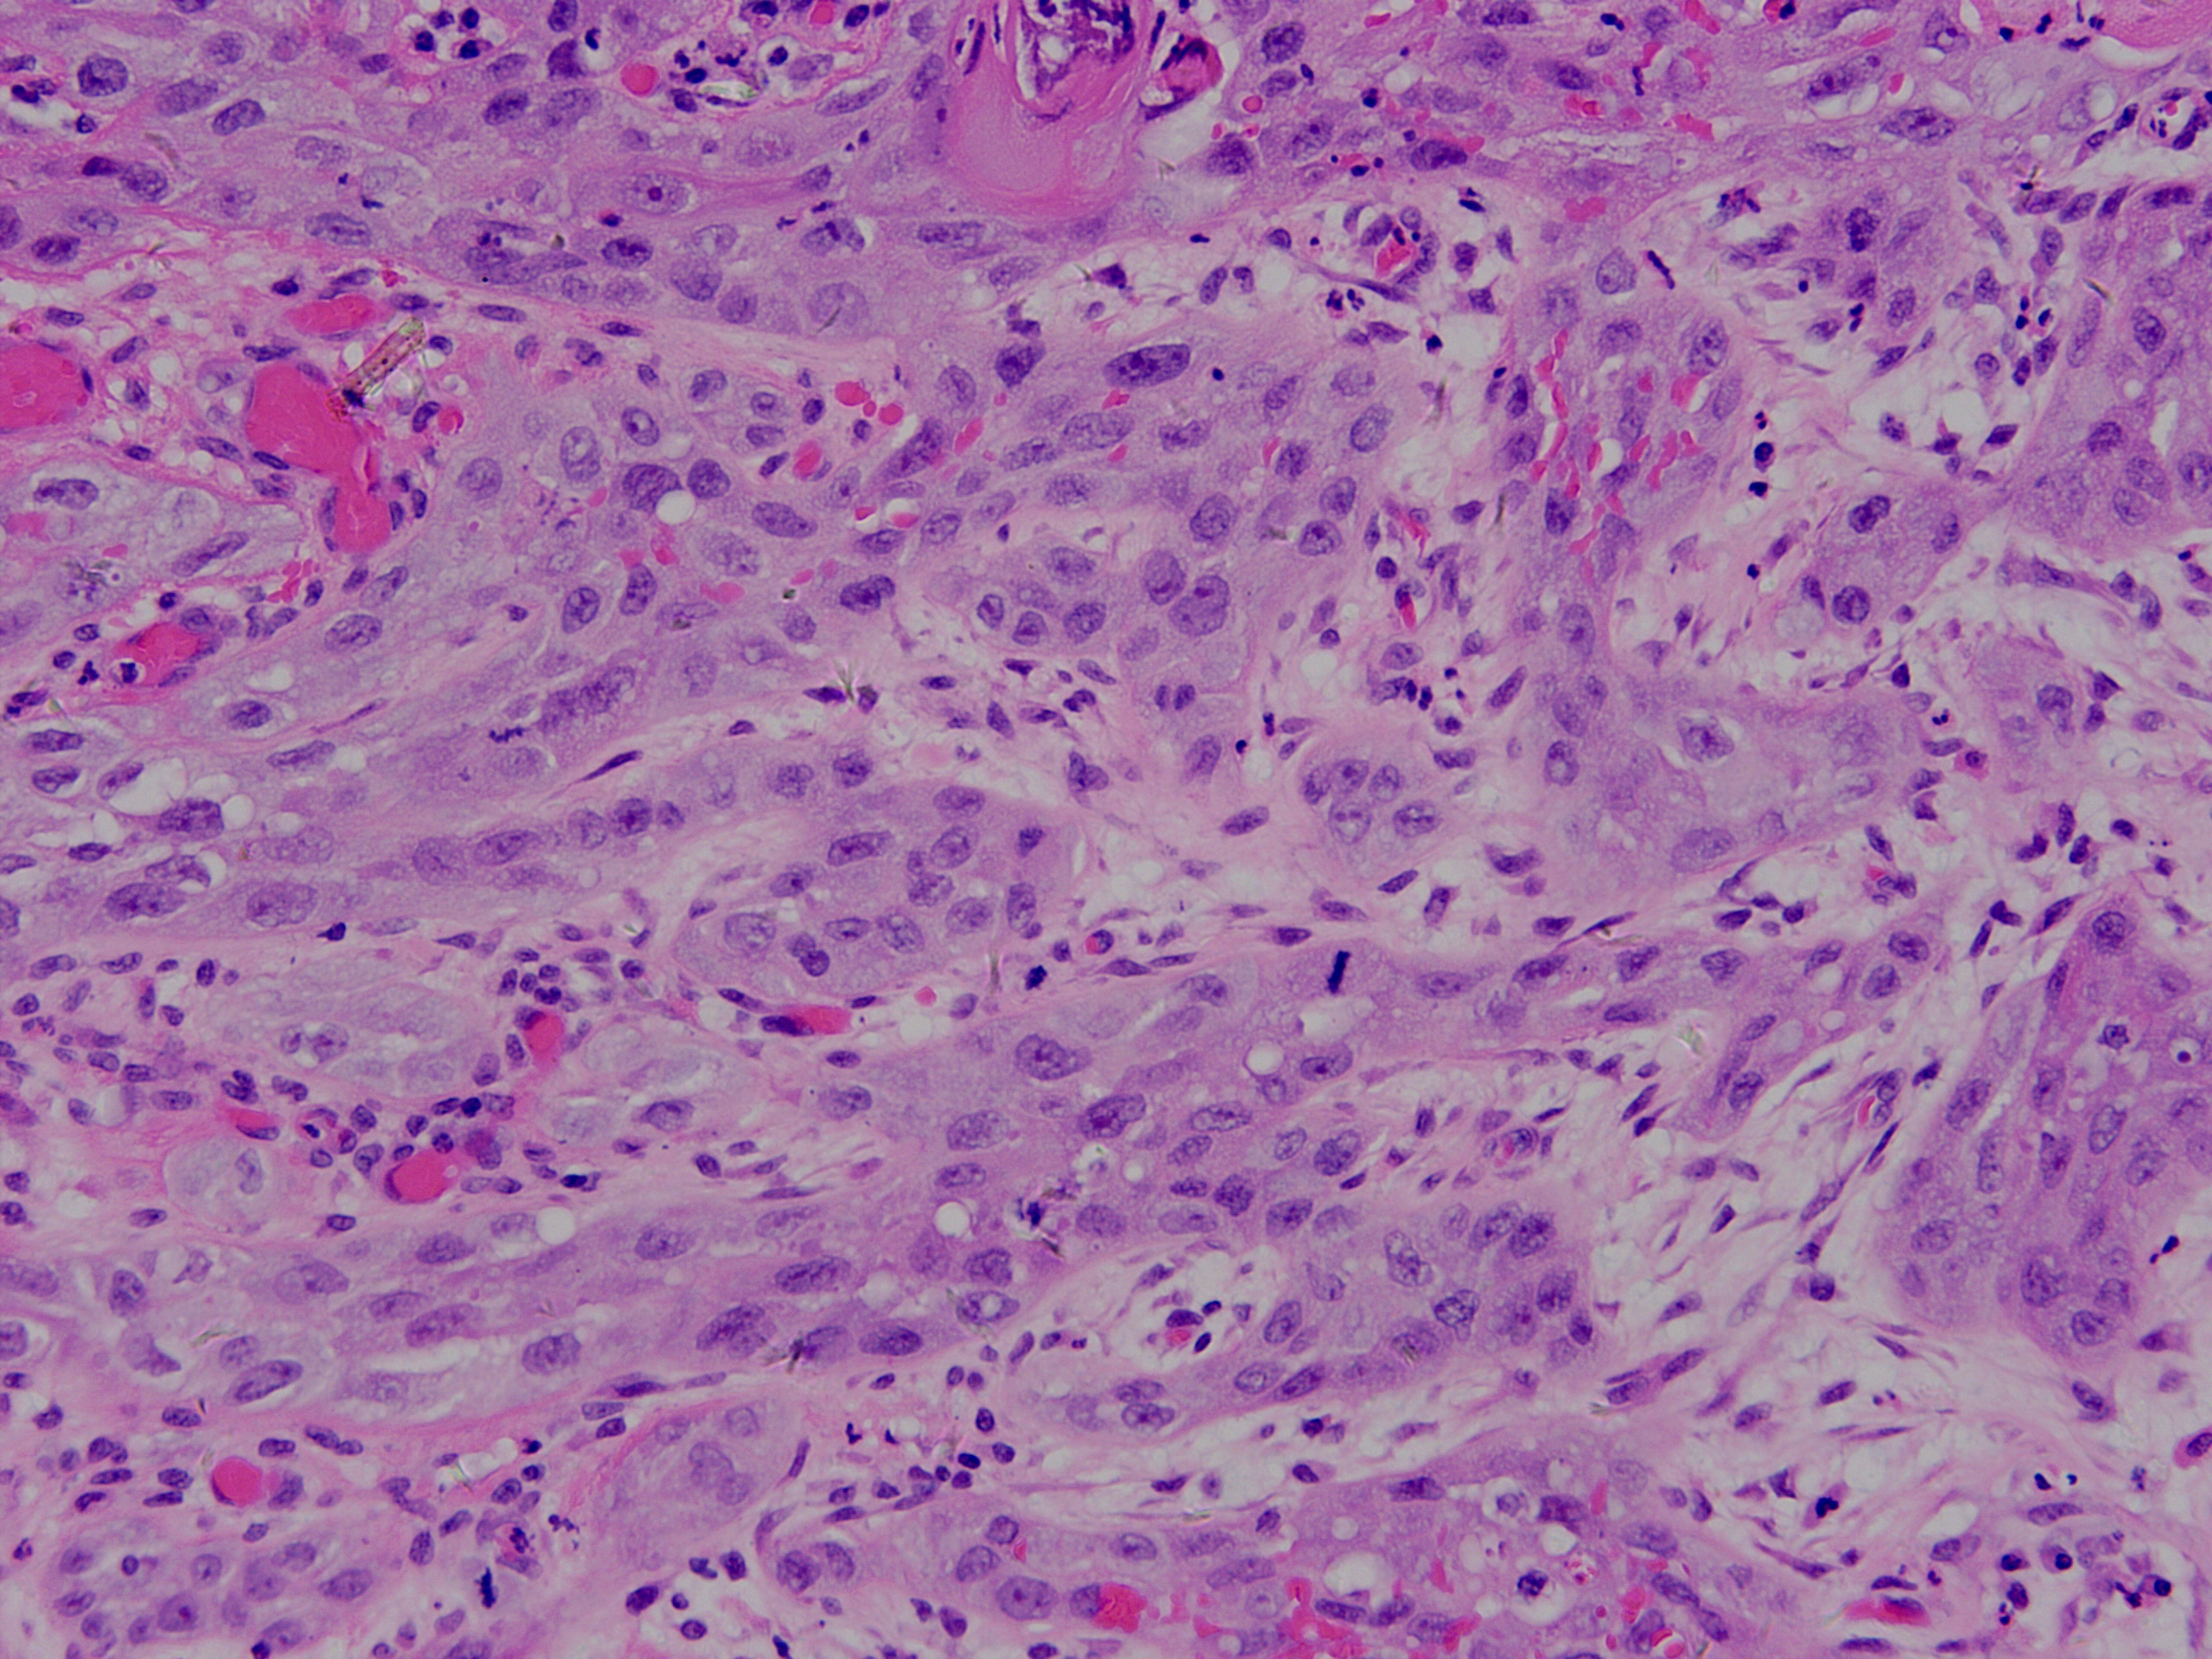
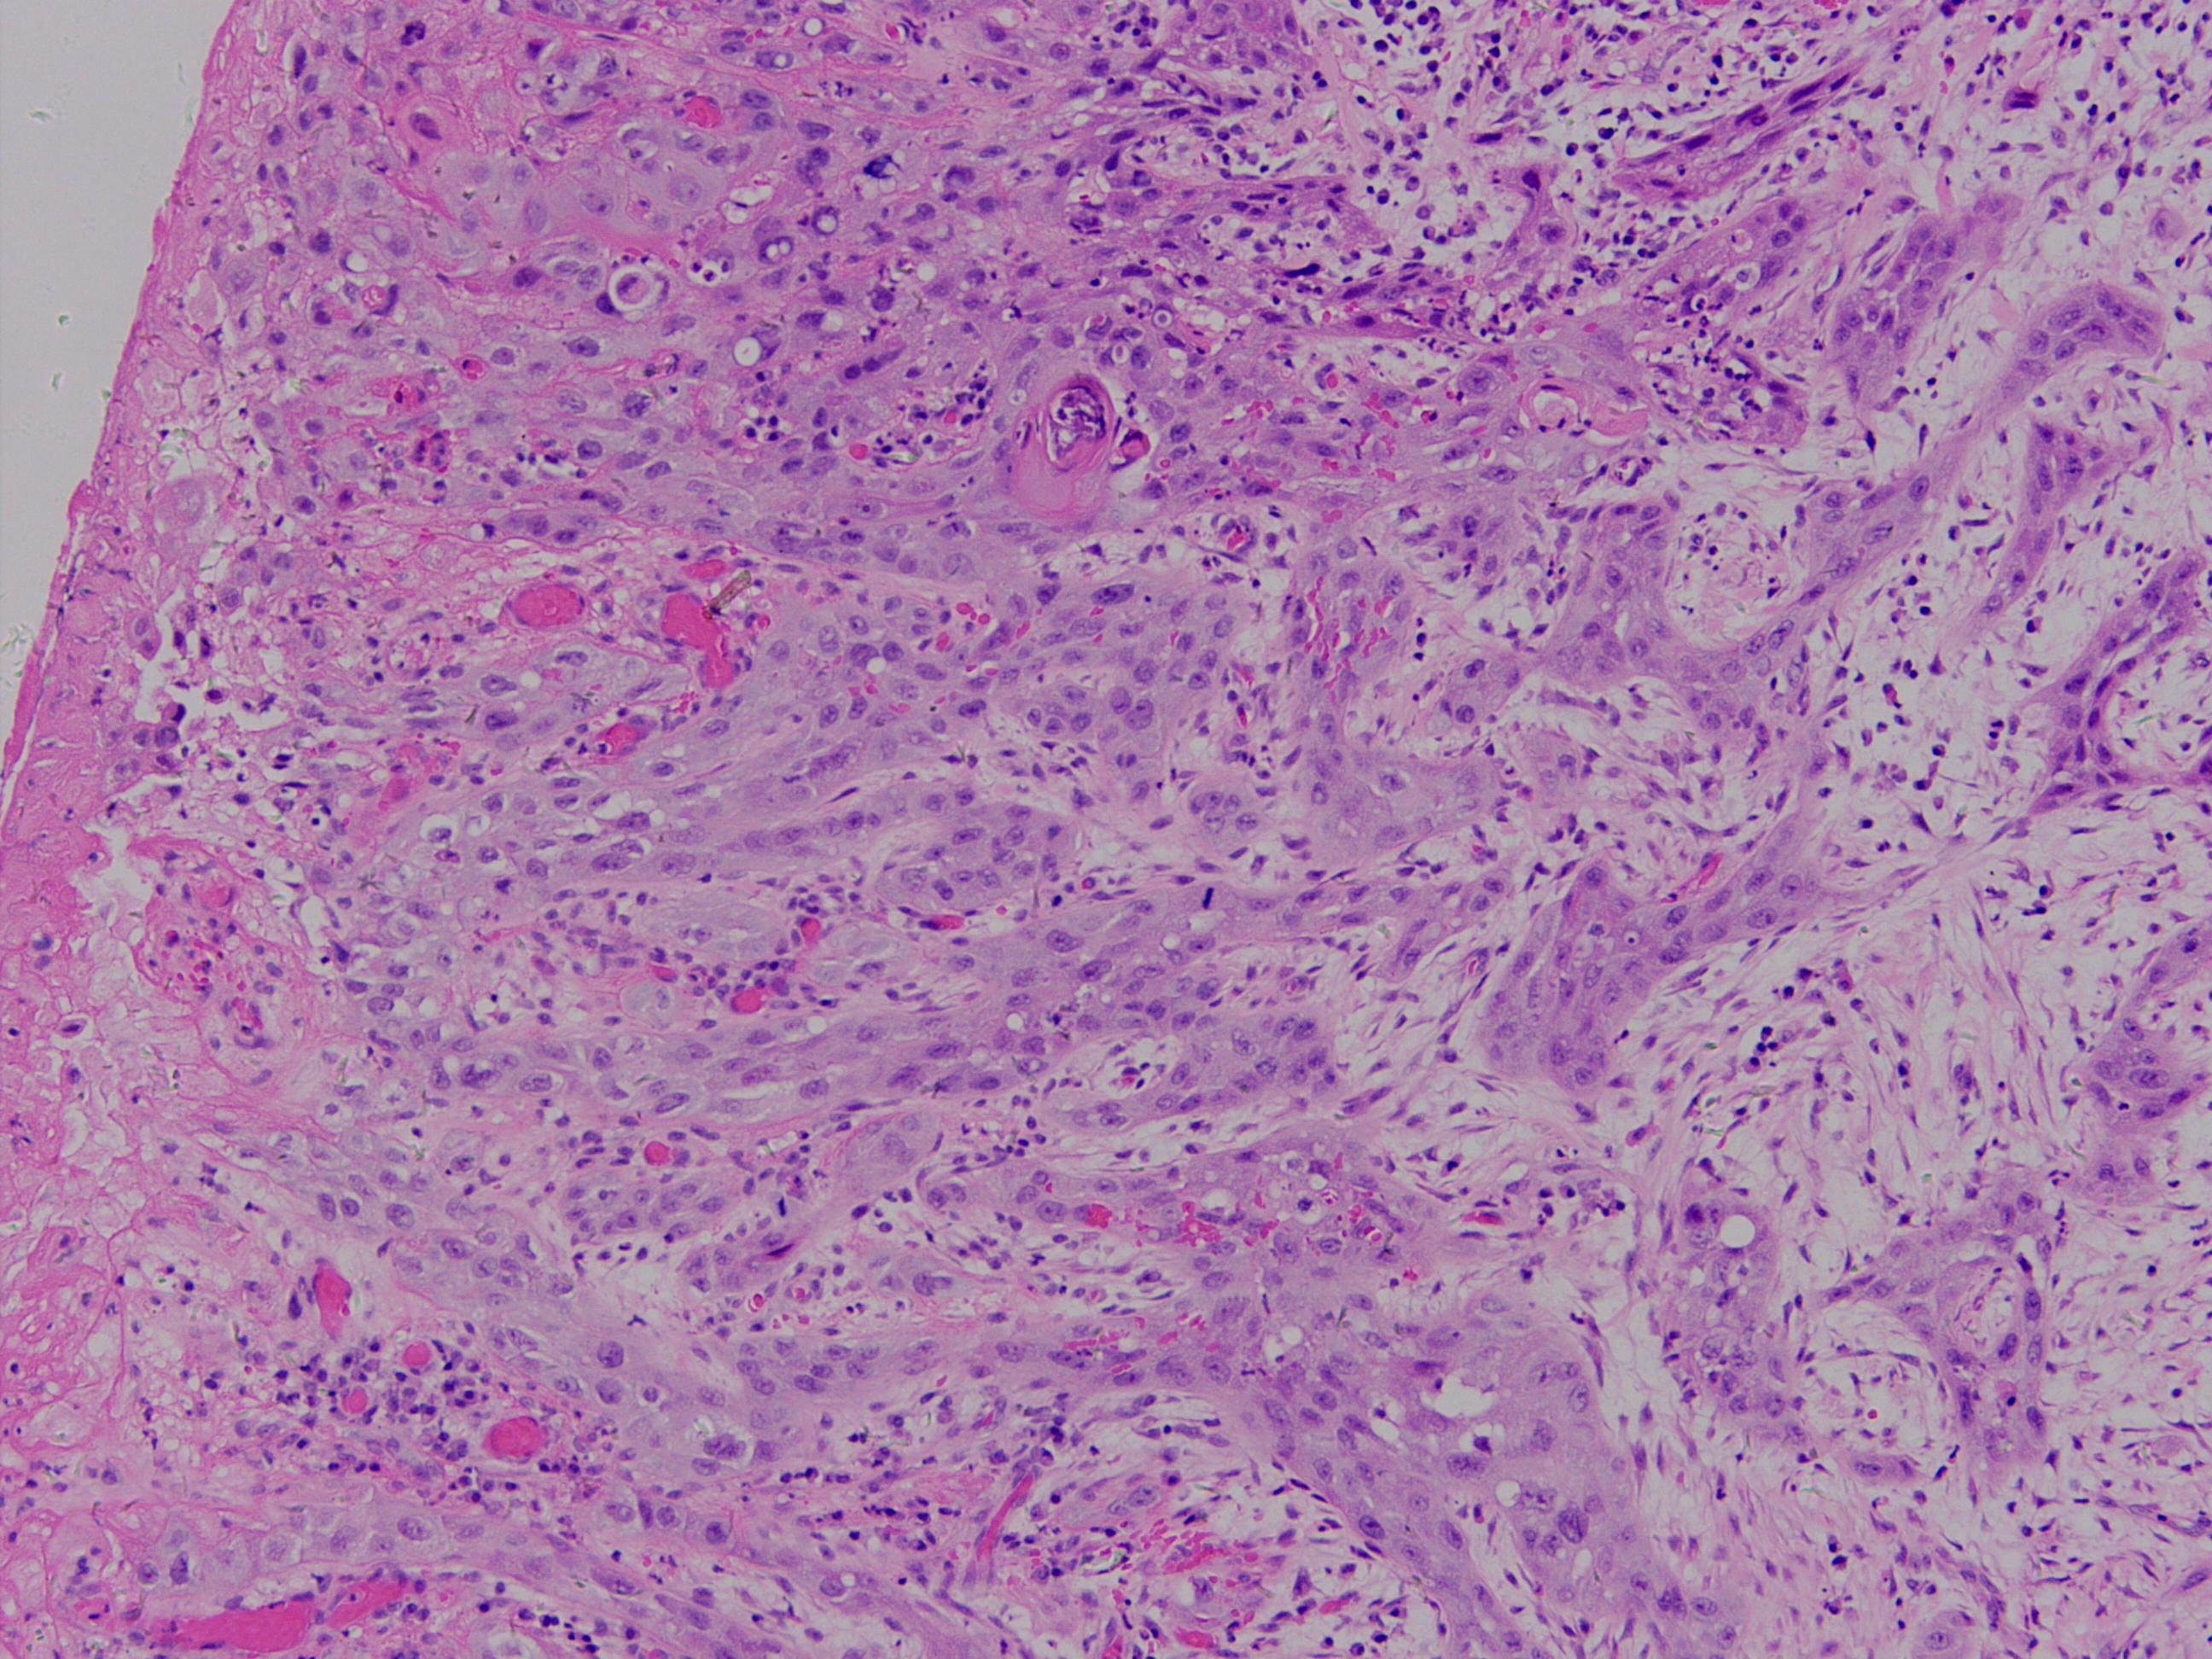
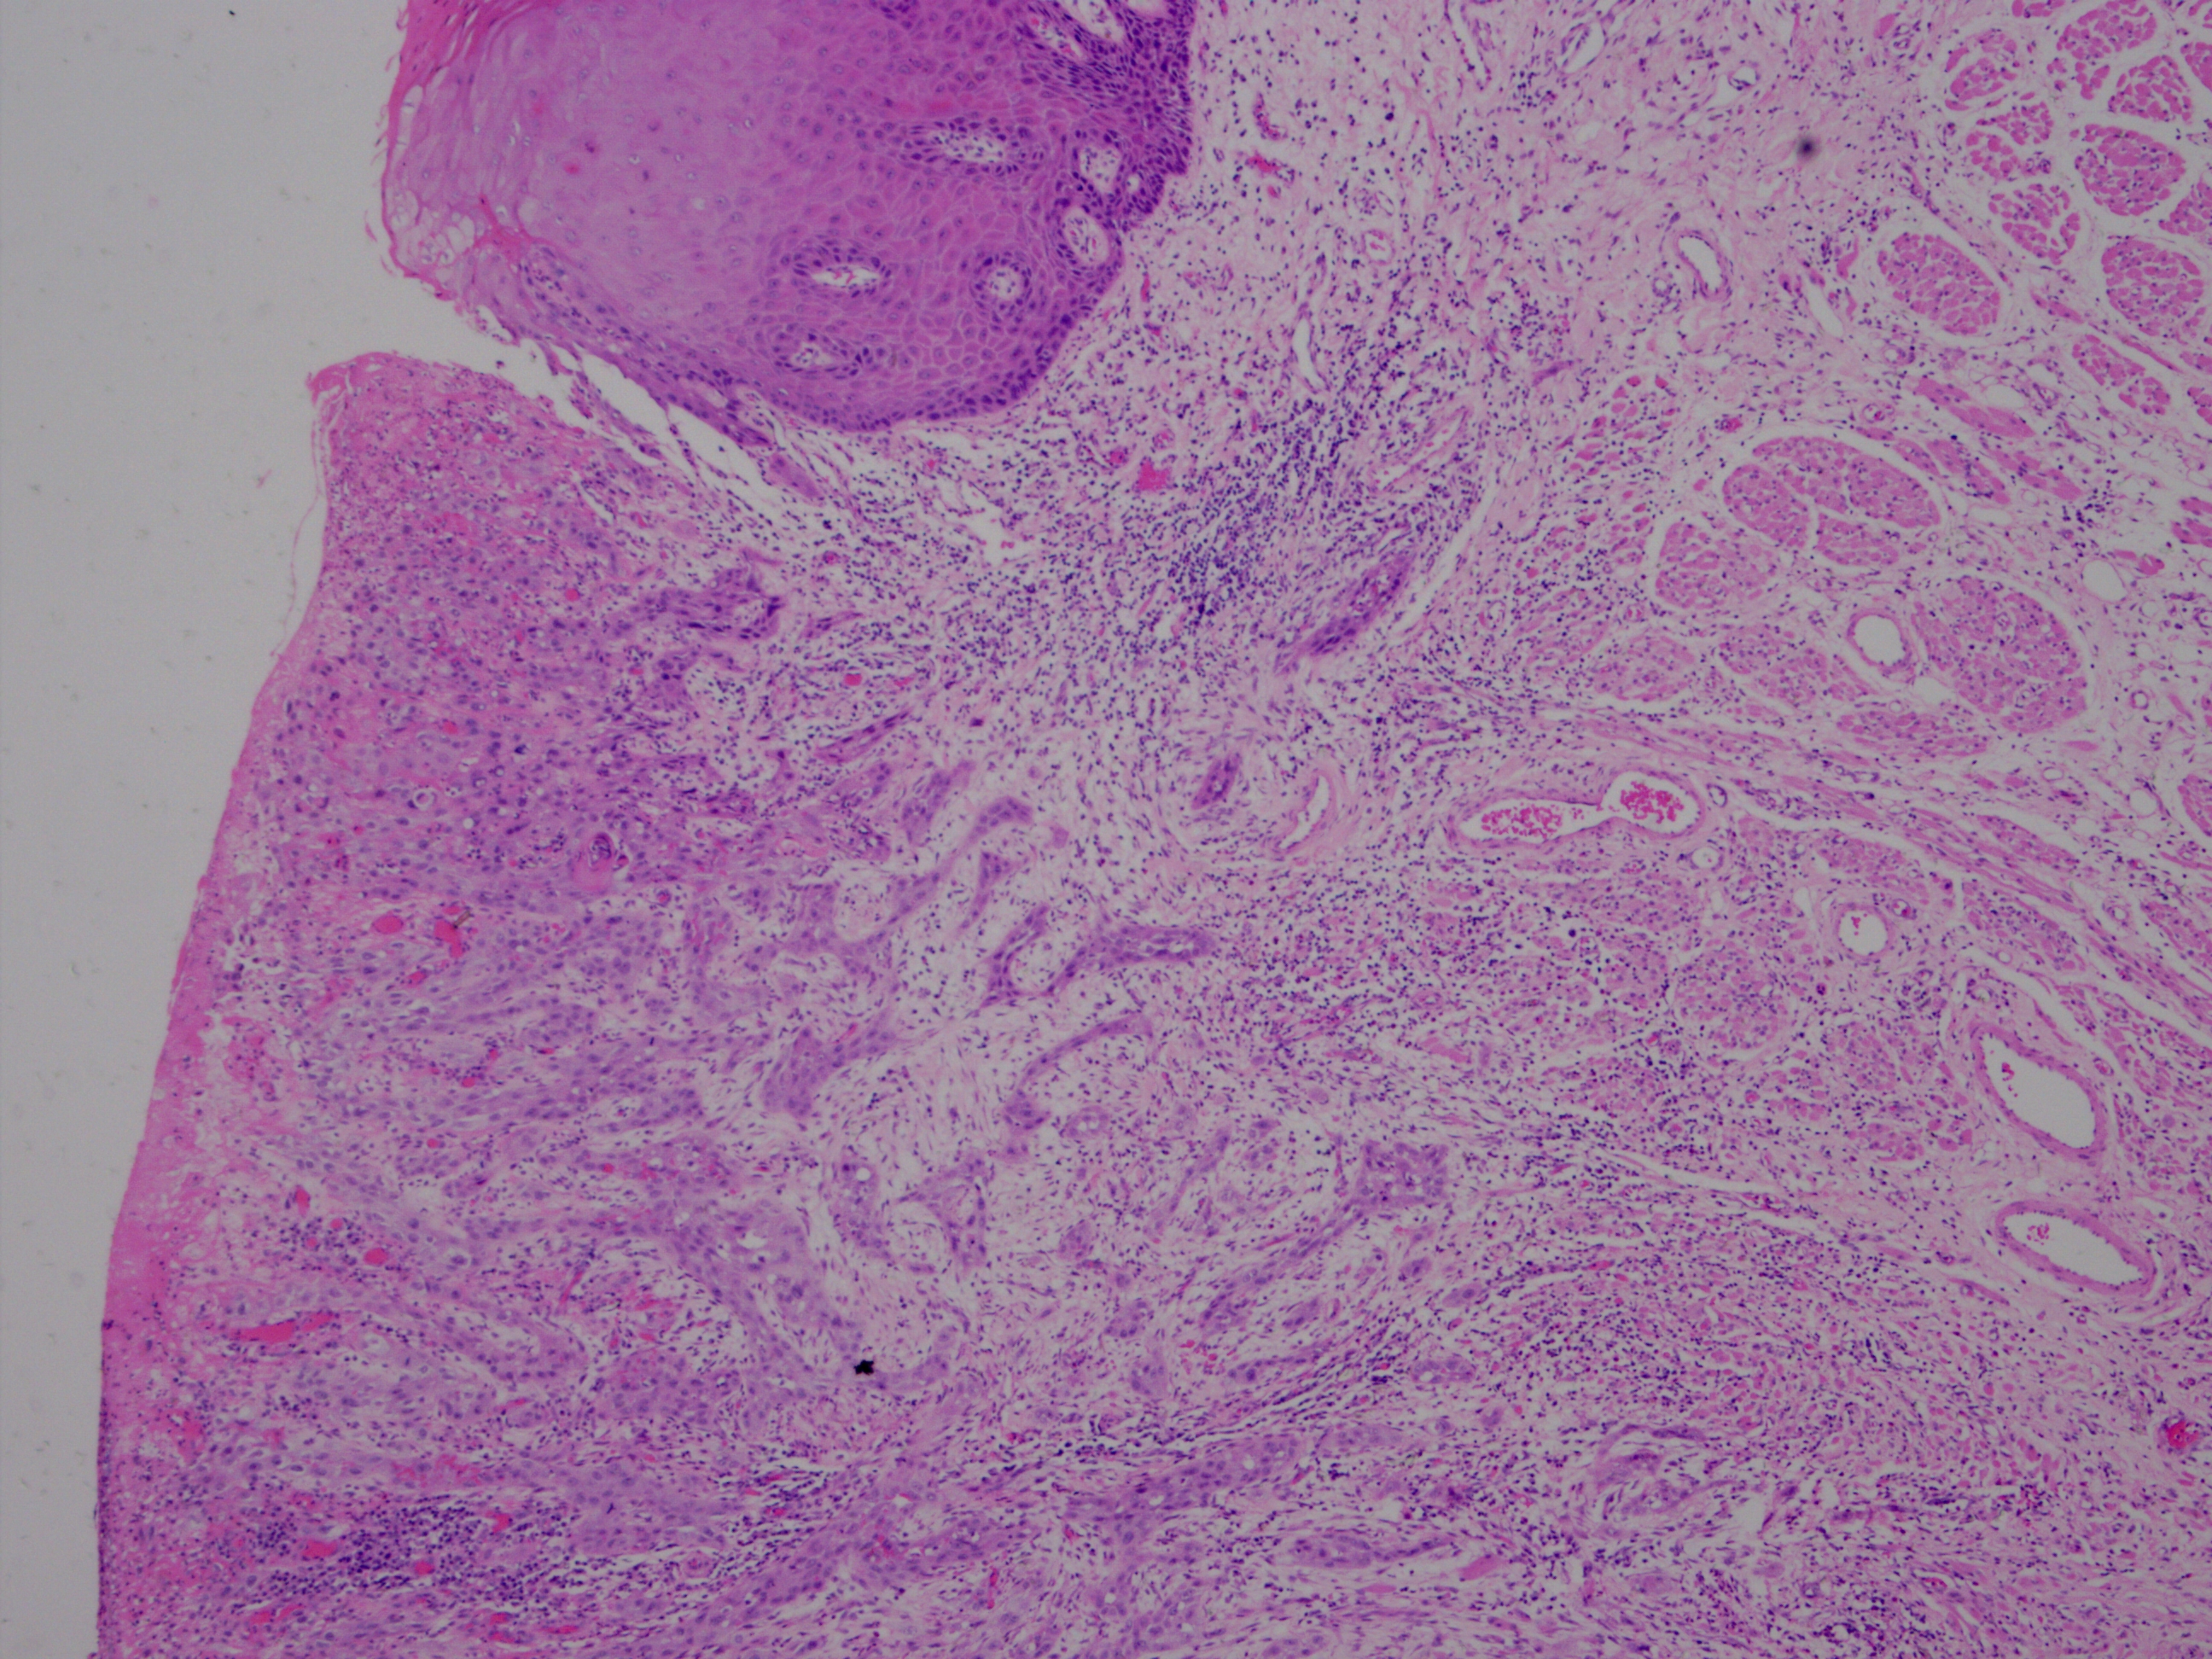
Light microscopy, hematoxylin and eosin stain, tissue from the tongue. In view is the lesion at original magnifications of x200, x100 and x40, in that order.
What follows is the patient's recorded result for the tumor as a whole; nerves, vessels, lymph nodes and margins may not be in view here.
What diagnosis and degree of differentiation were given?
Moderately differentiated squamous cell carcinoma of the tongue.
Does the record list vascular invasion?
No.
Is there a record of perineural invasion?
No.
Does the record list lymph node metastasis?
No, none was recorded.
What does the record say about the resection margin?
Negative.